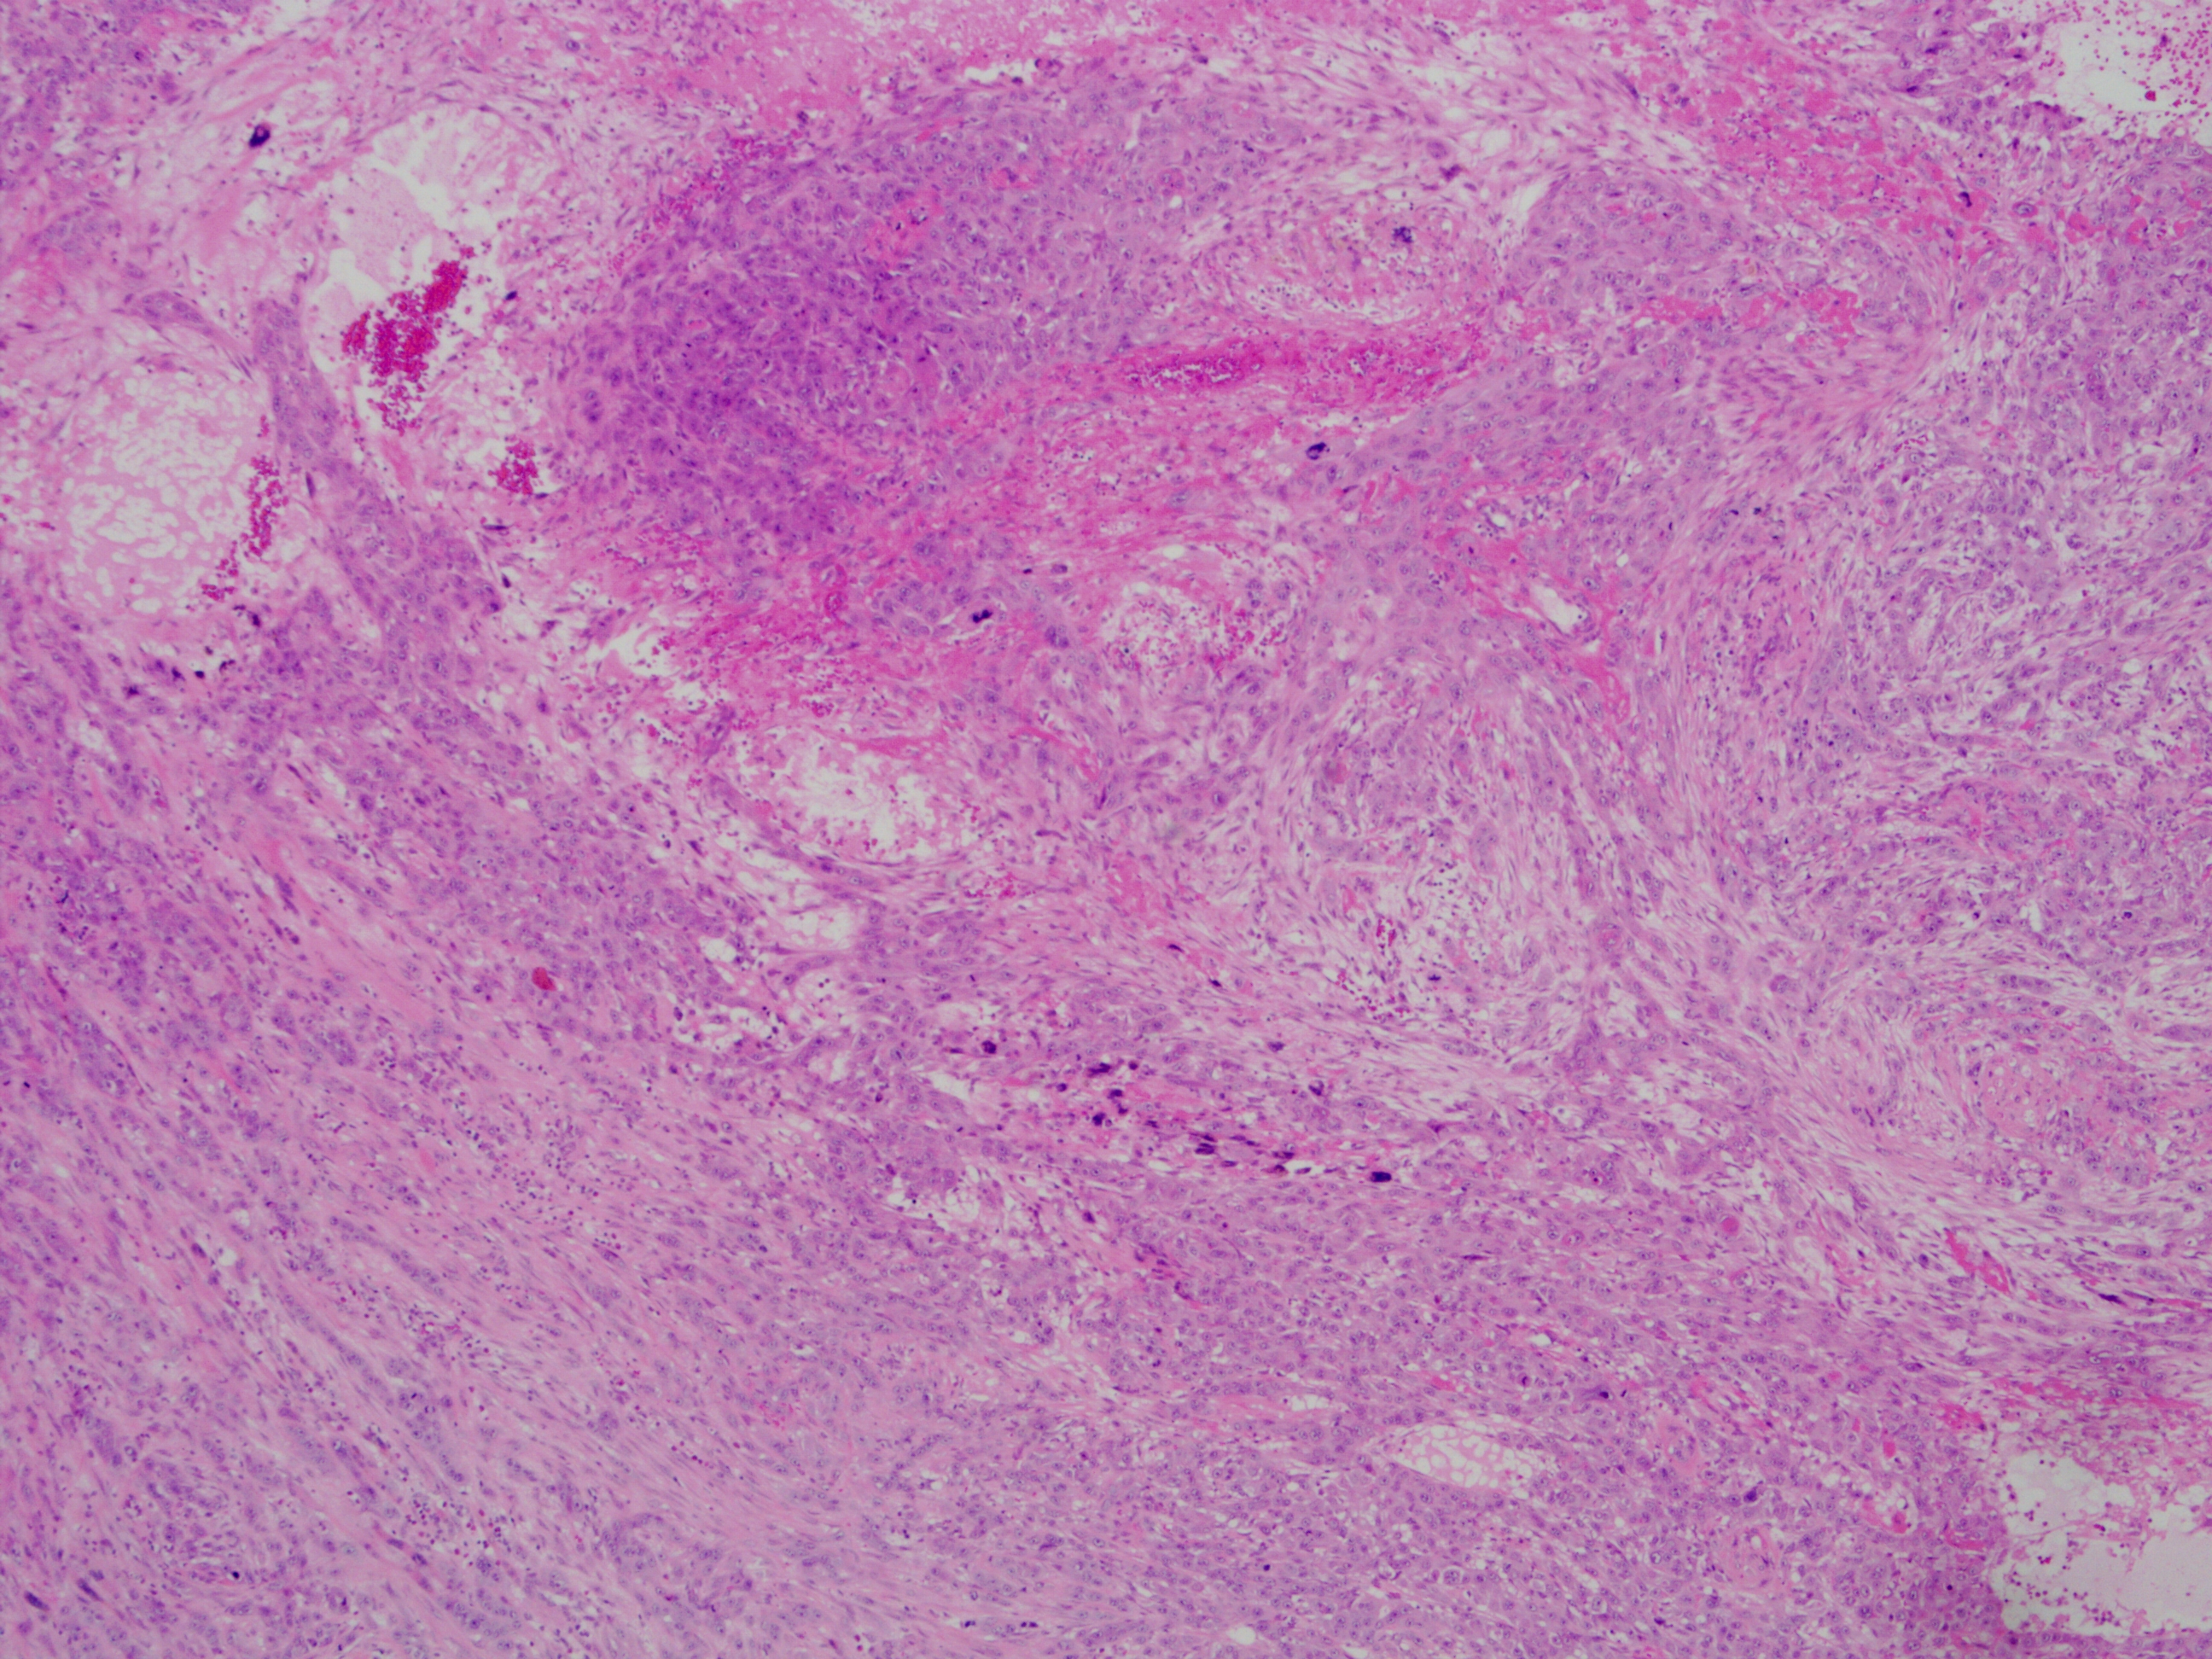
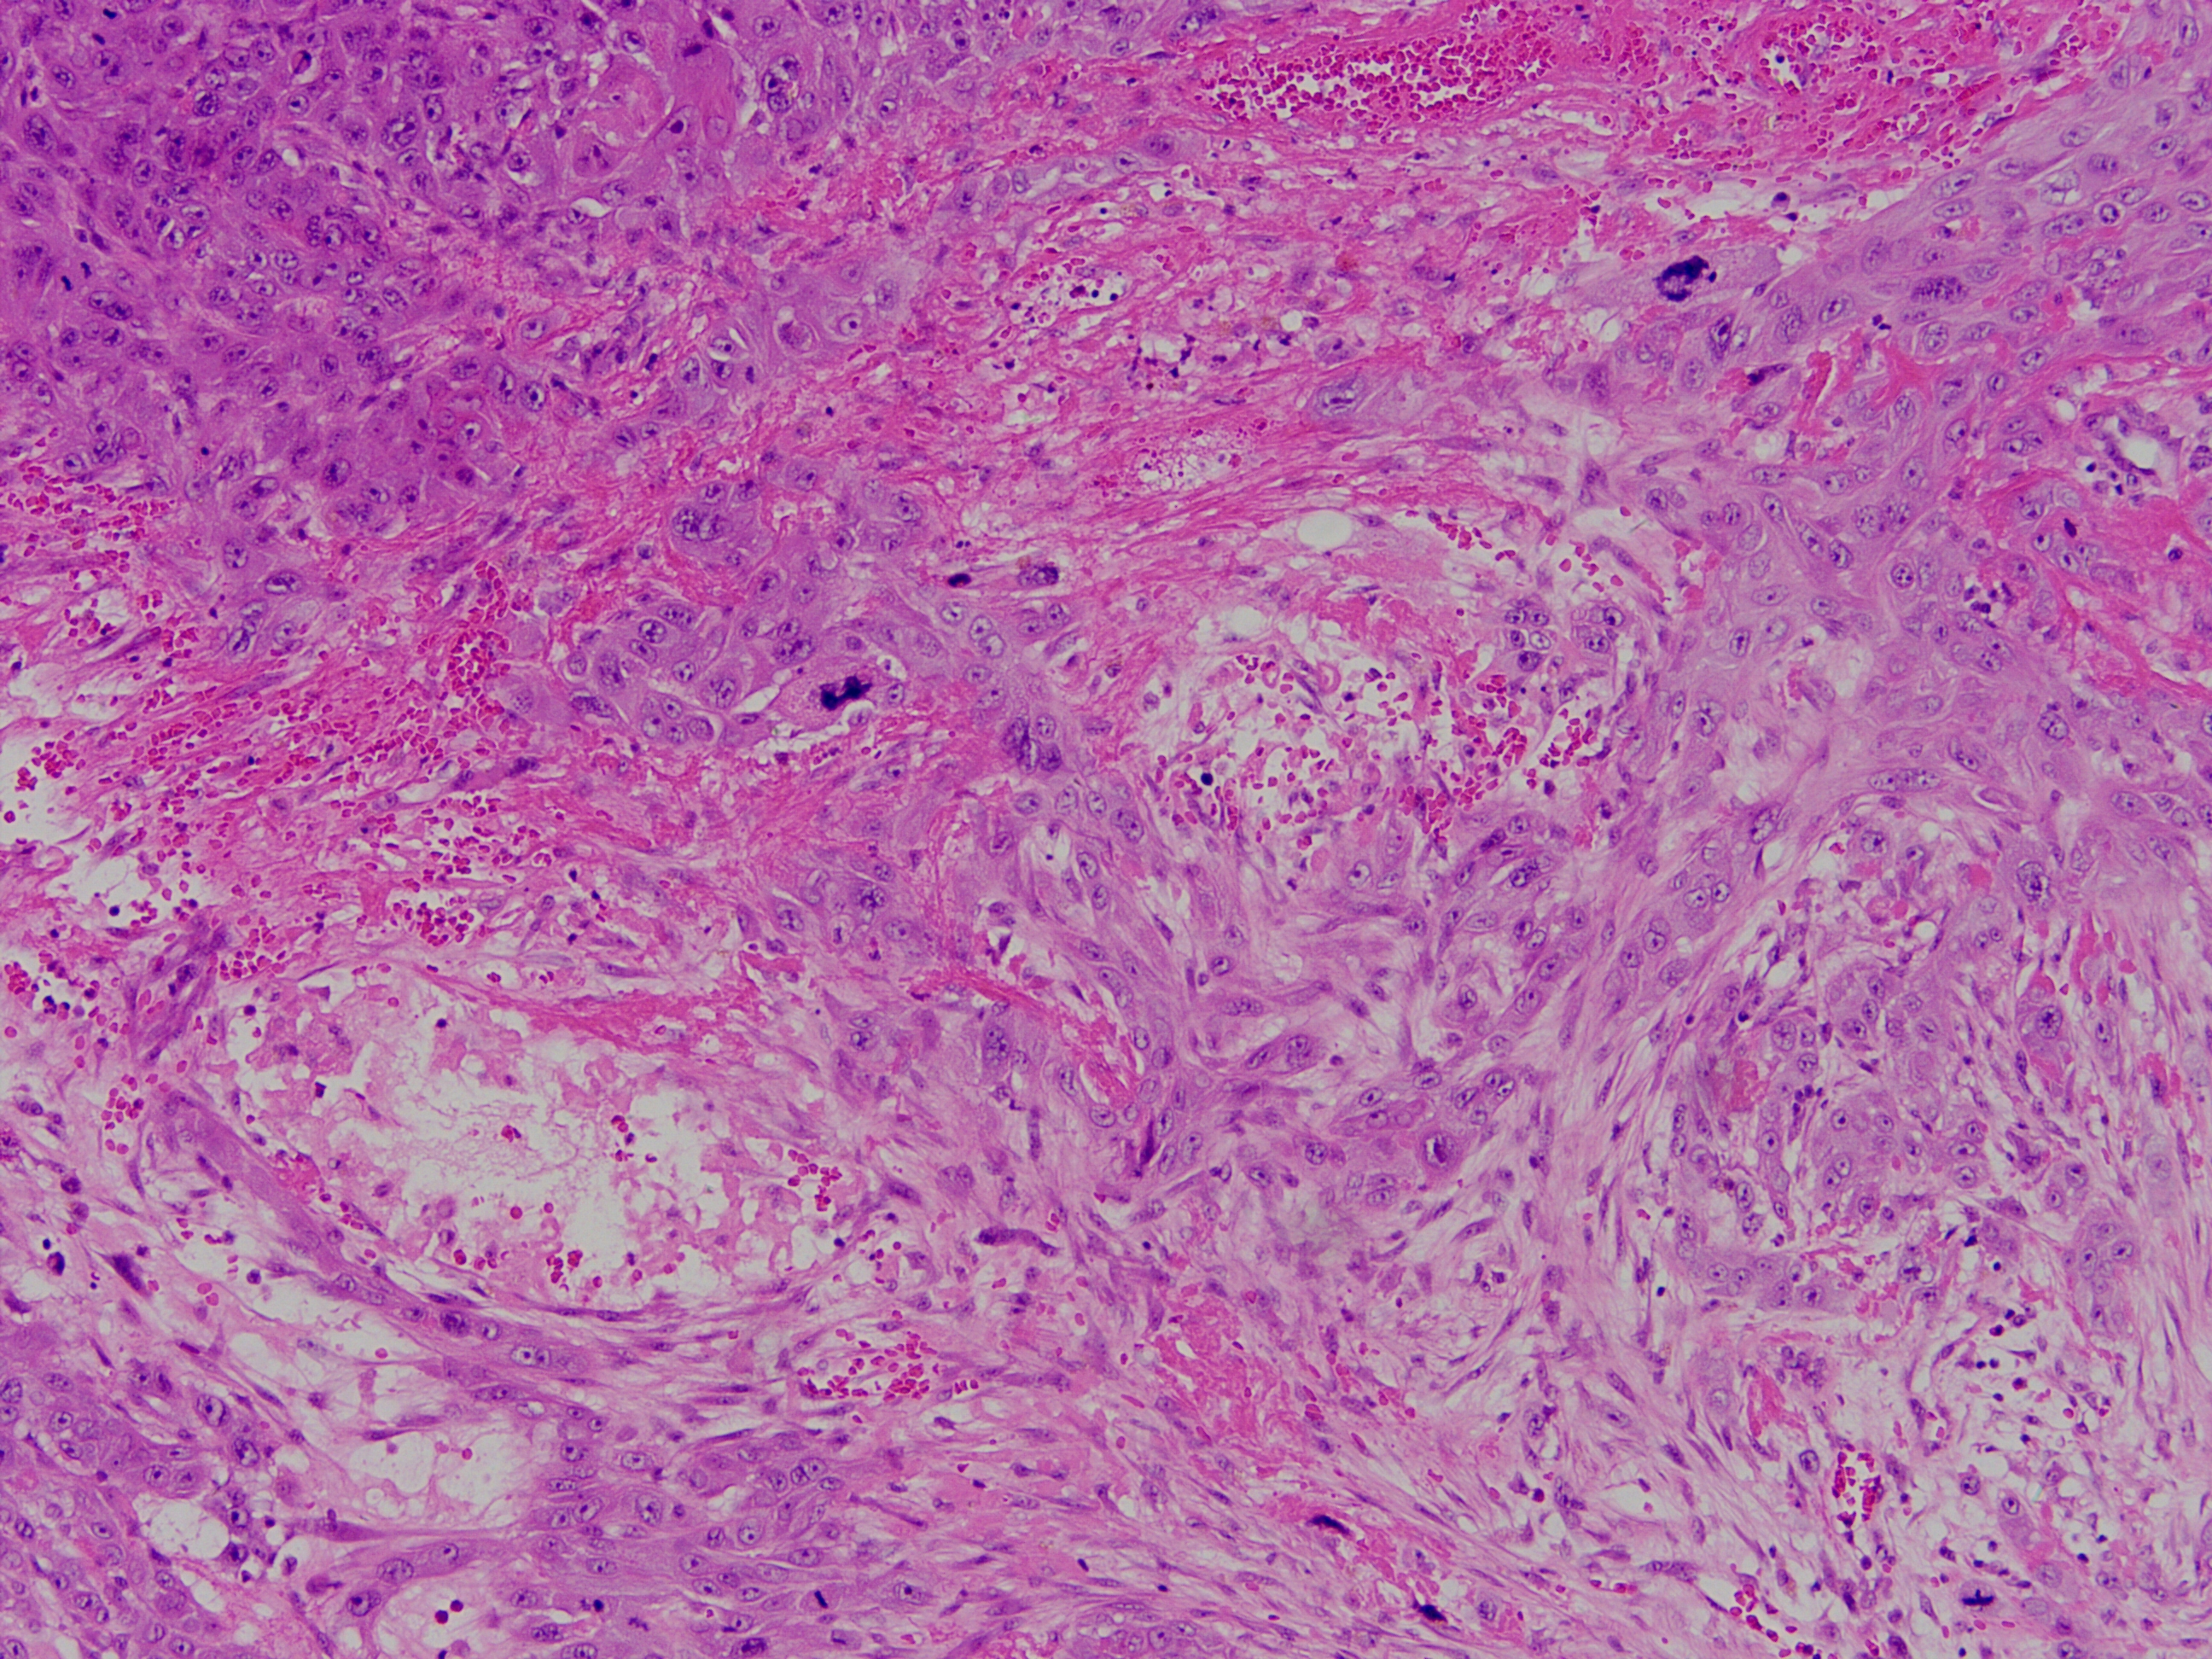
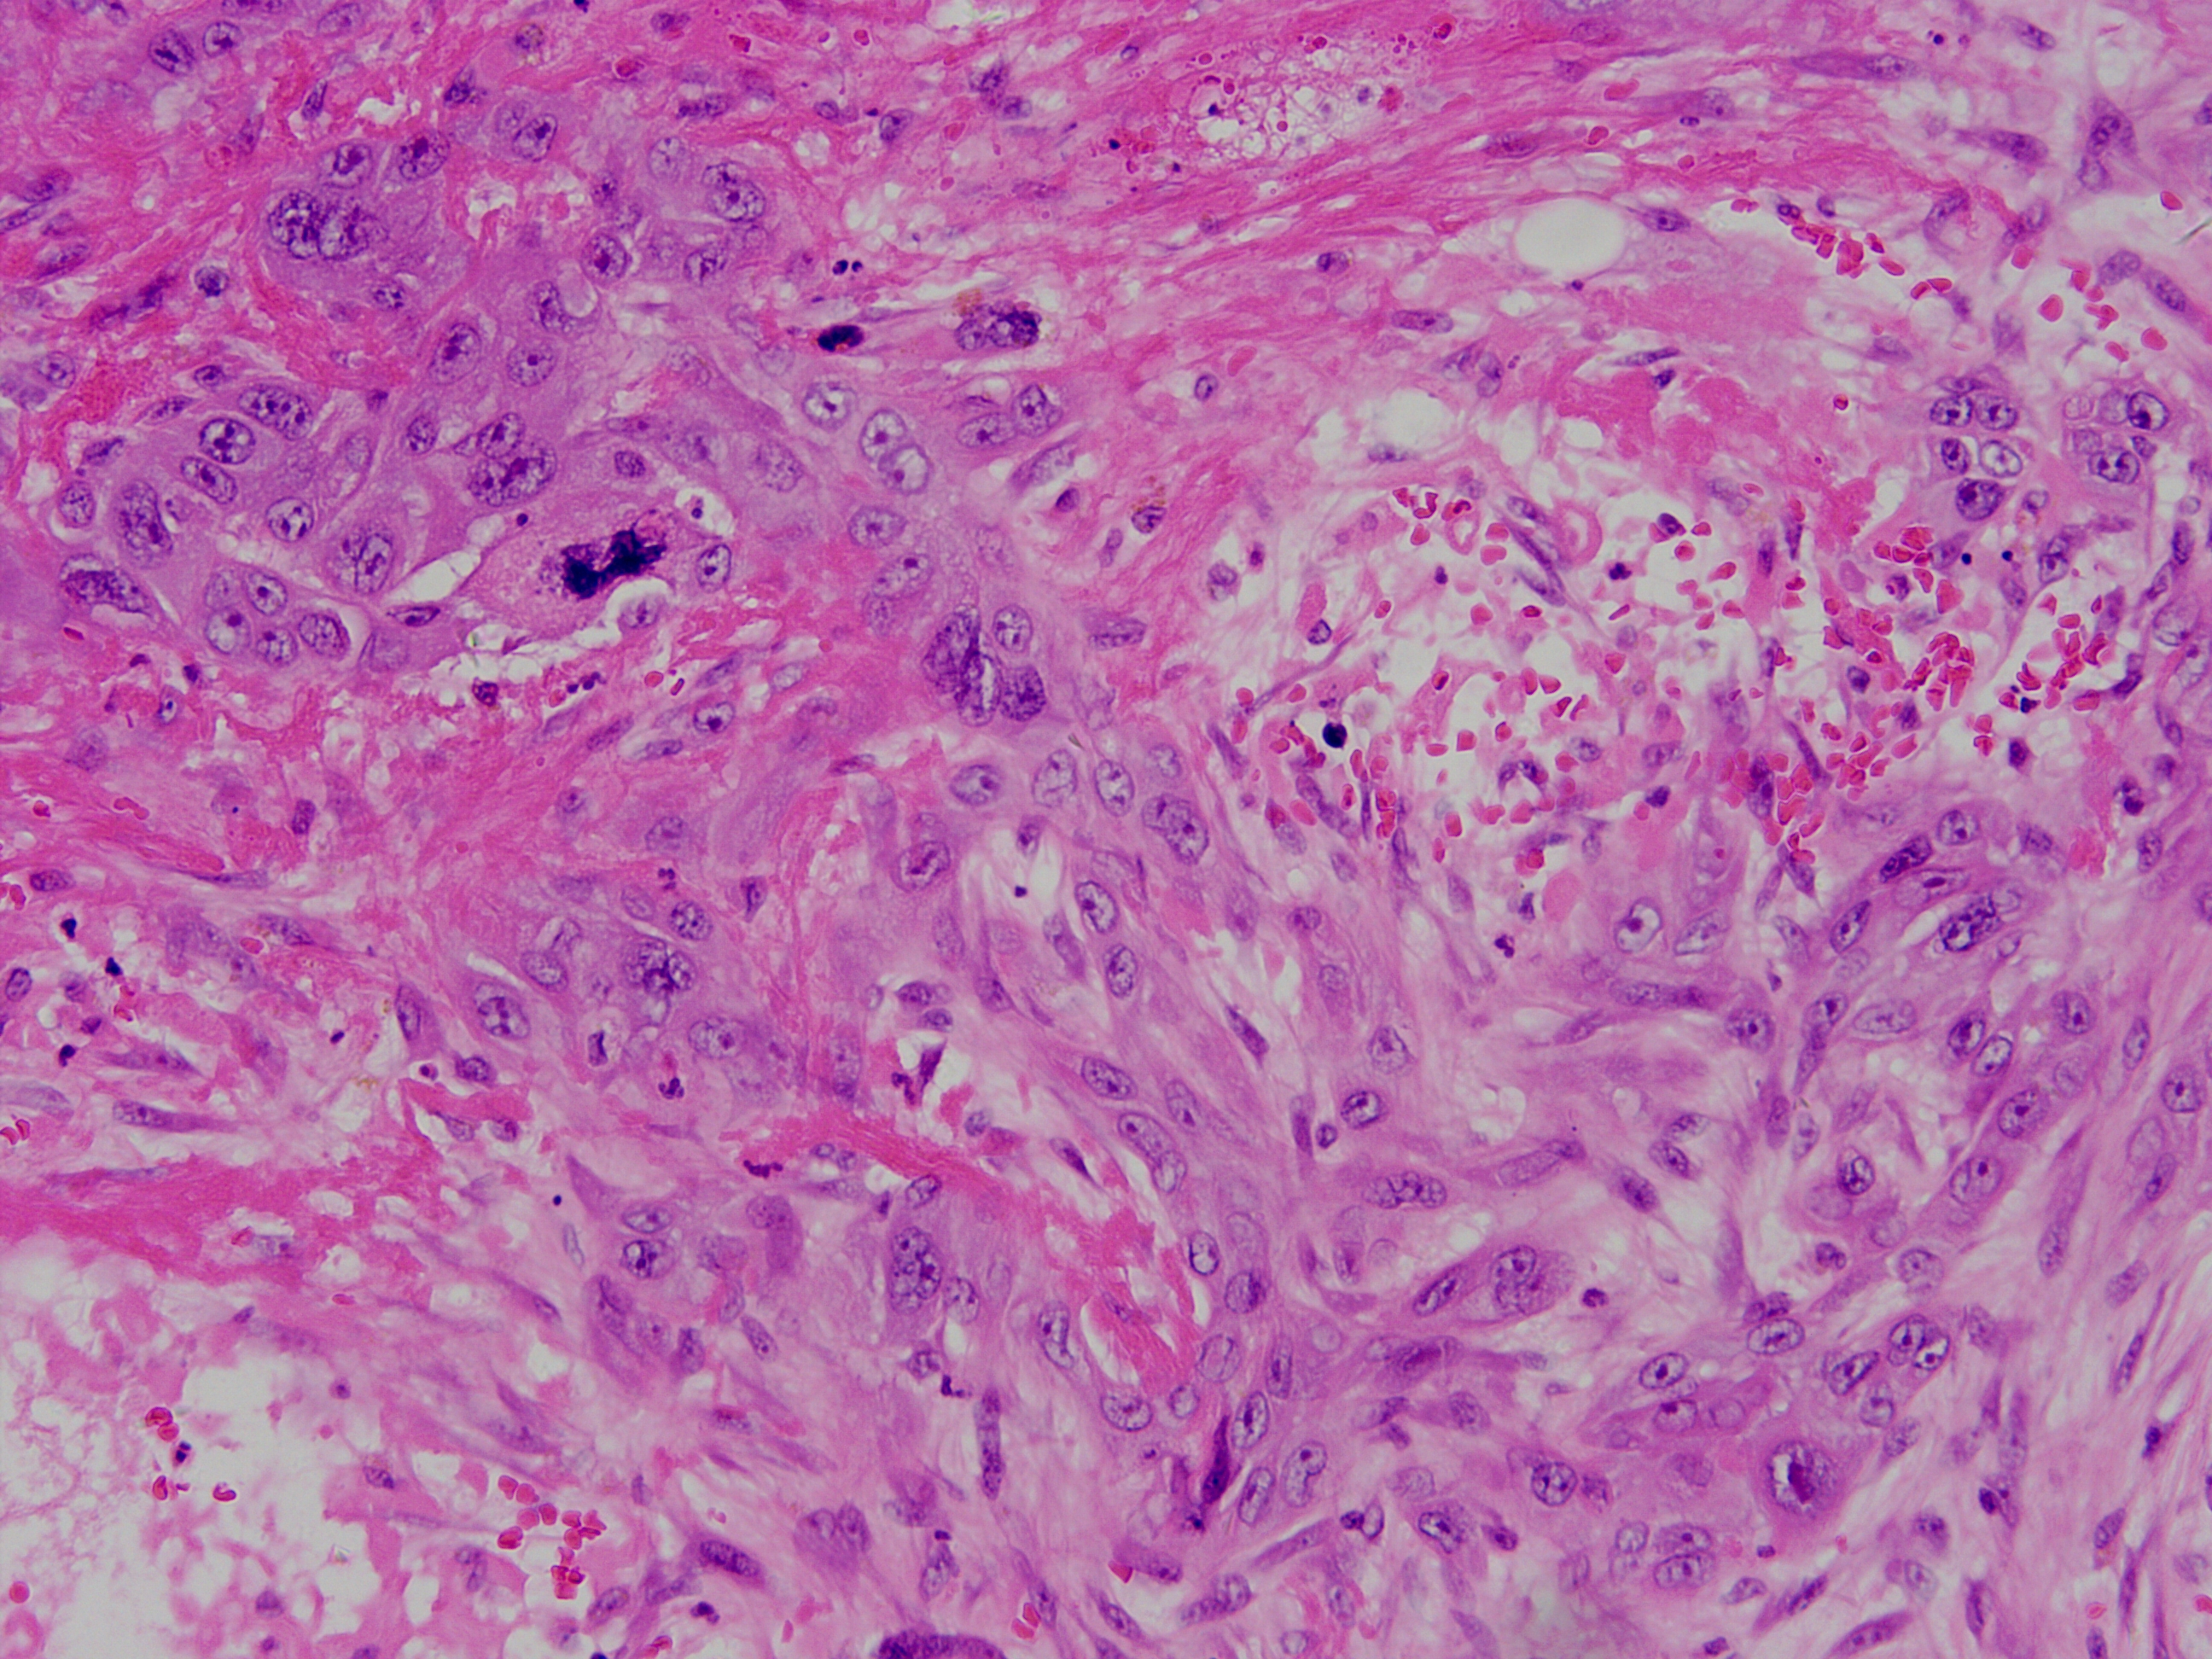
H&E-stained tissue from a patient who had surgery for a lesion of the tongue. The photos show the central part of the tumor with objectives of 4×, 10× and 20×, in that order.
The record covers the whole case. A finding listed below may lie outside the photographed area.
{
  "diagnosis": "oral squamous cell carcinoma",
  "differentiation": "poorly differentiated",
  "recorded_in_chart": {
    "vascular_invasion": false,
    "perineural_invasion": false,
    "lymph_node_metastasis": false,
    "surgical_margin": "negative"
  }
}